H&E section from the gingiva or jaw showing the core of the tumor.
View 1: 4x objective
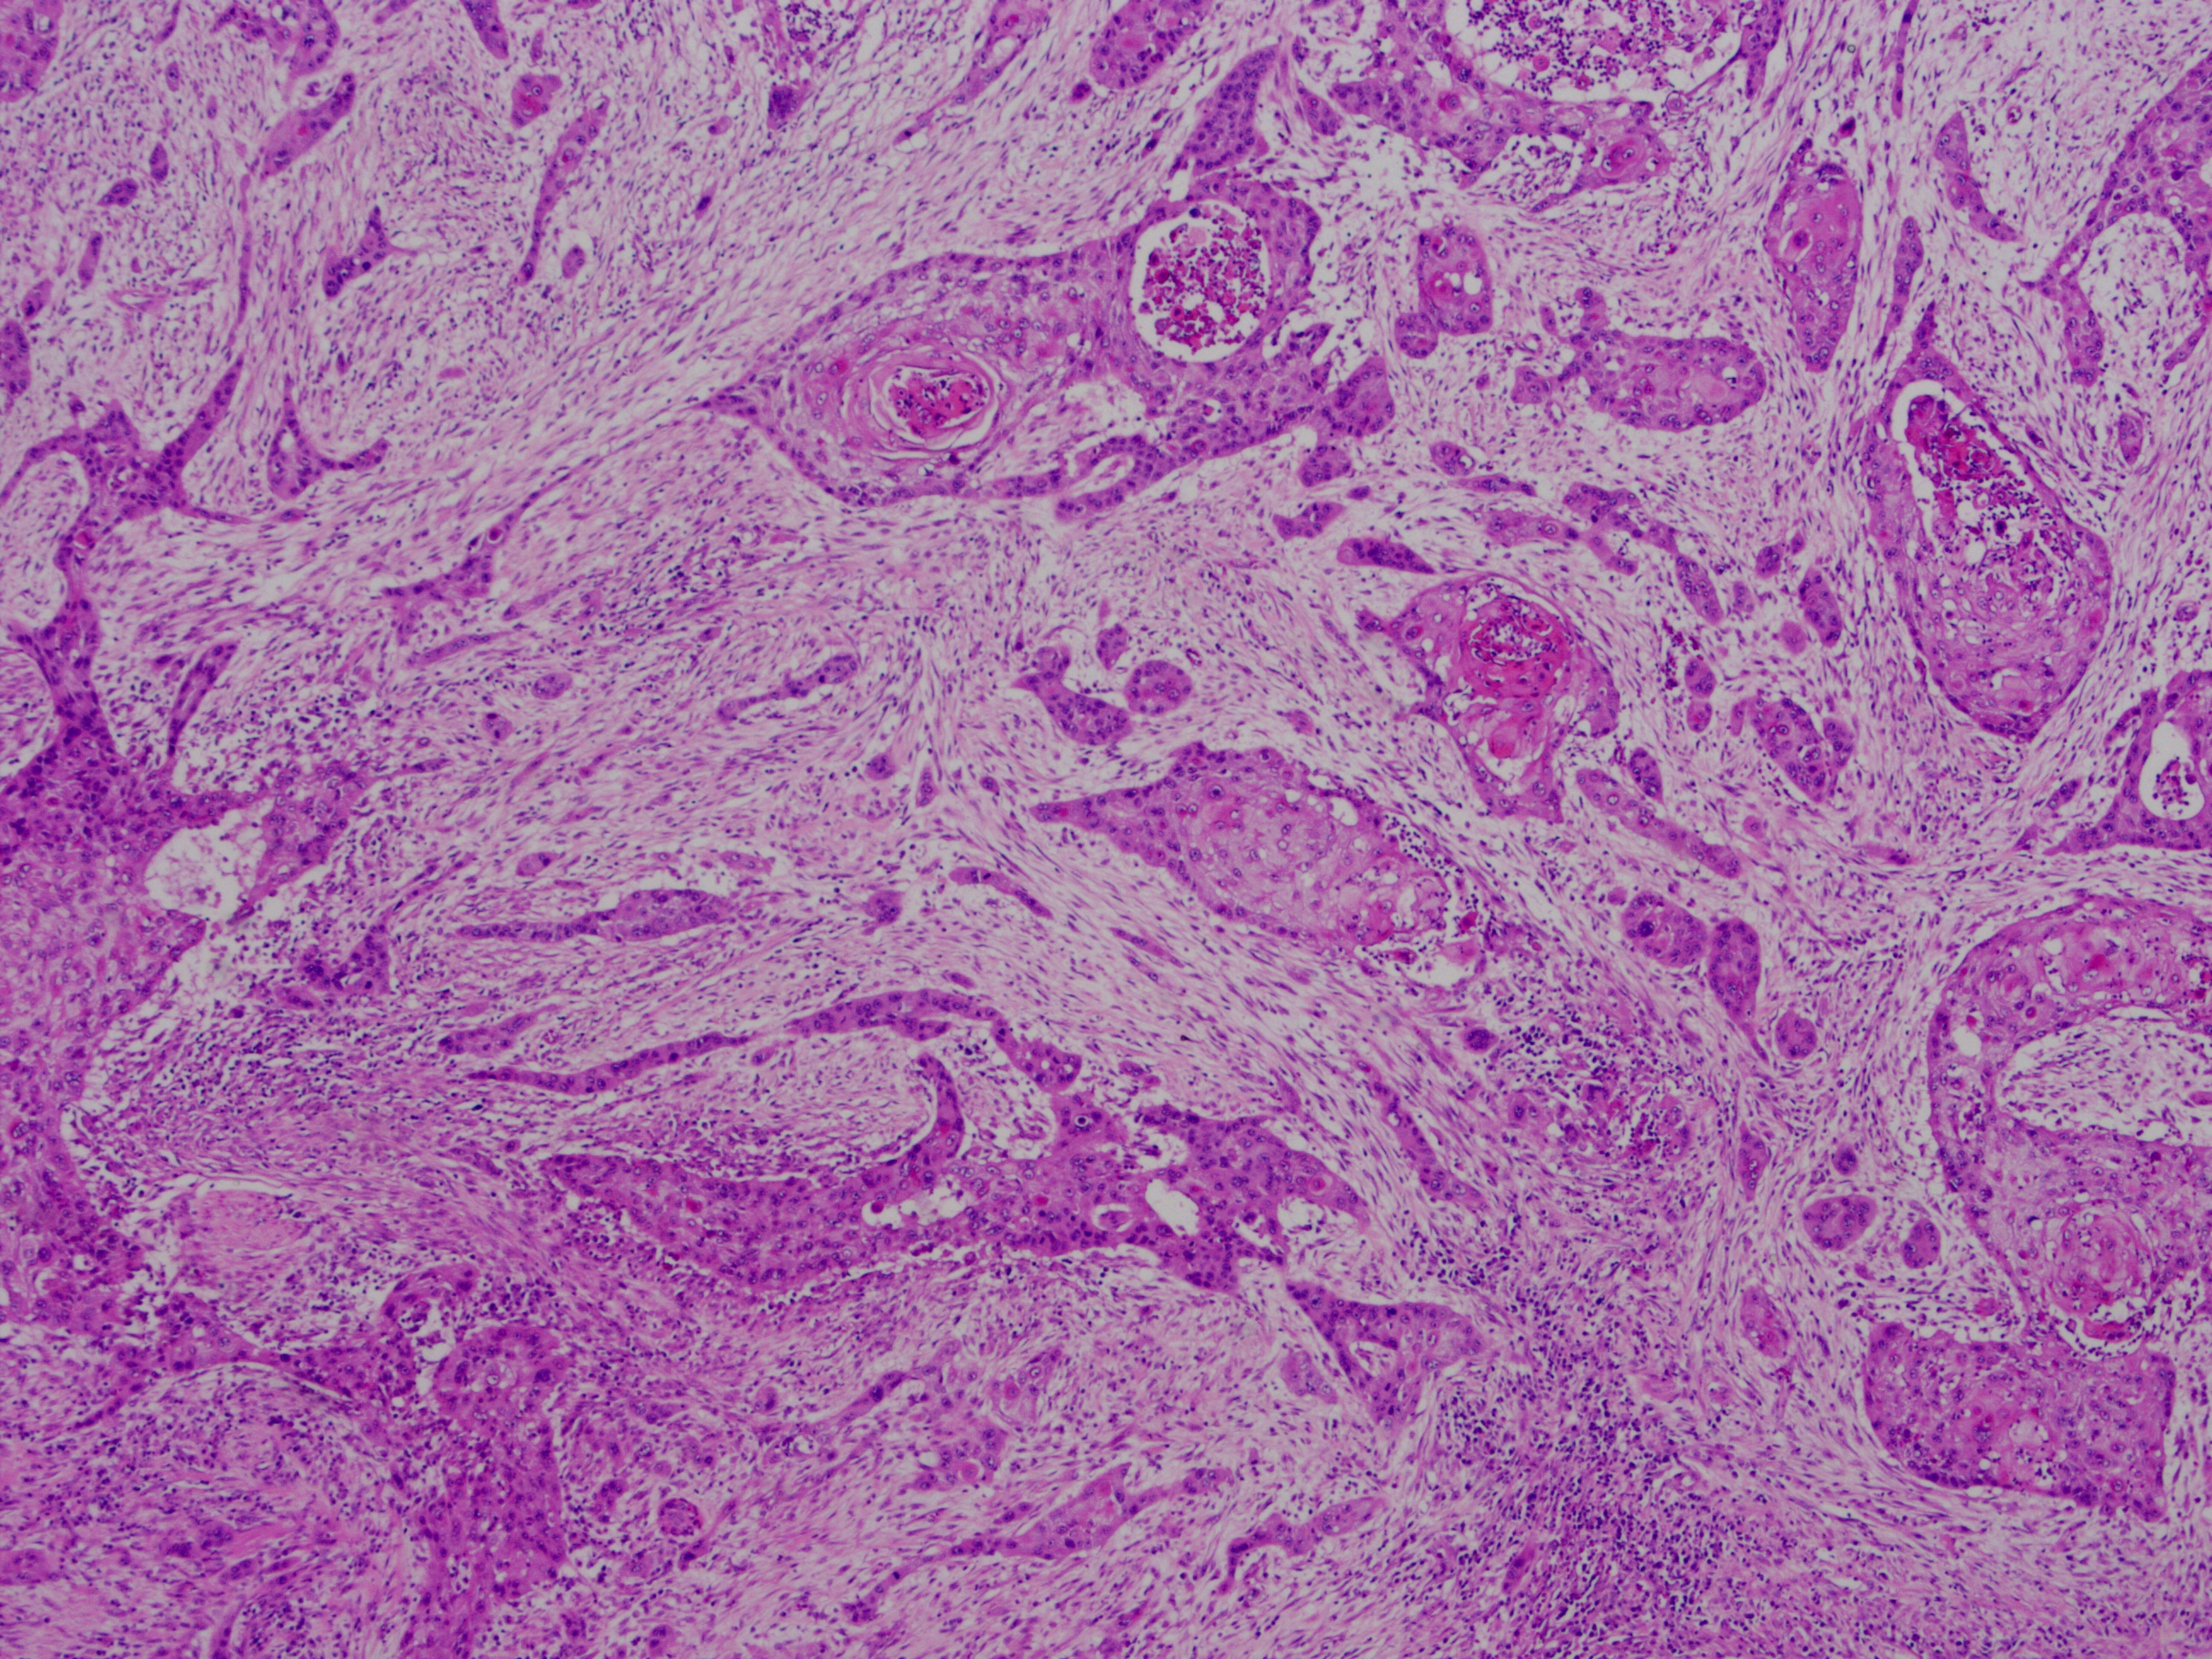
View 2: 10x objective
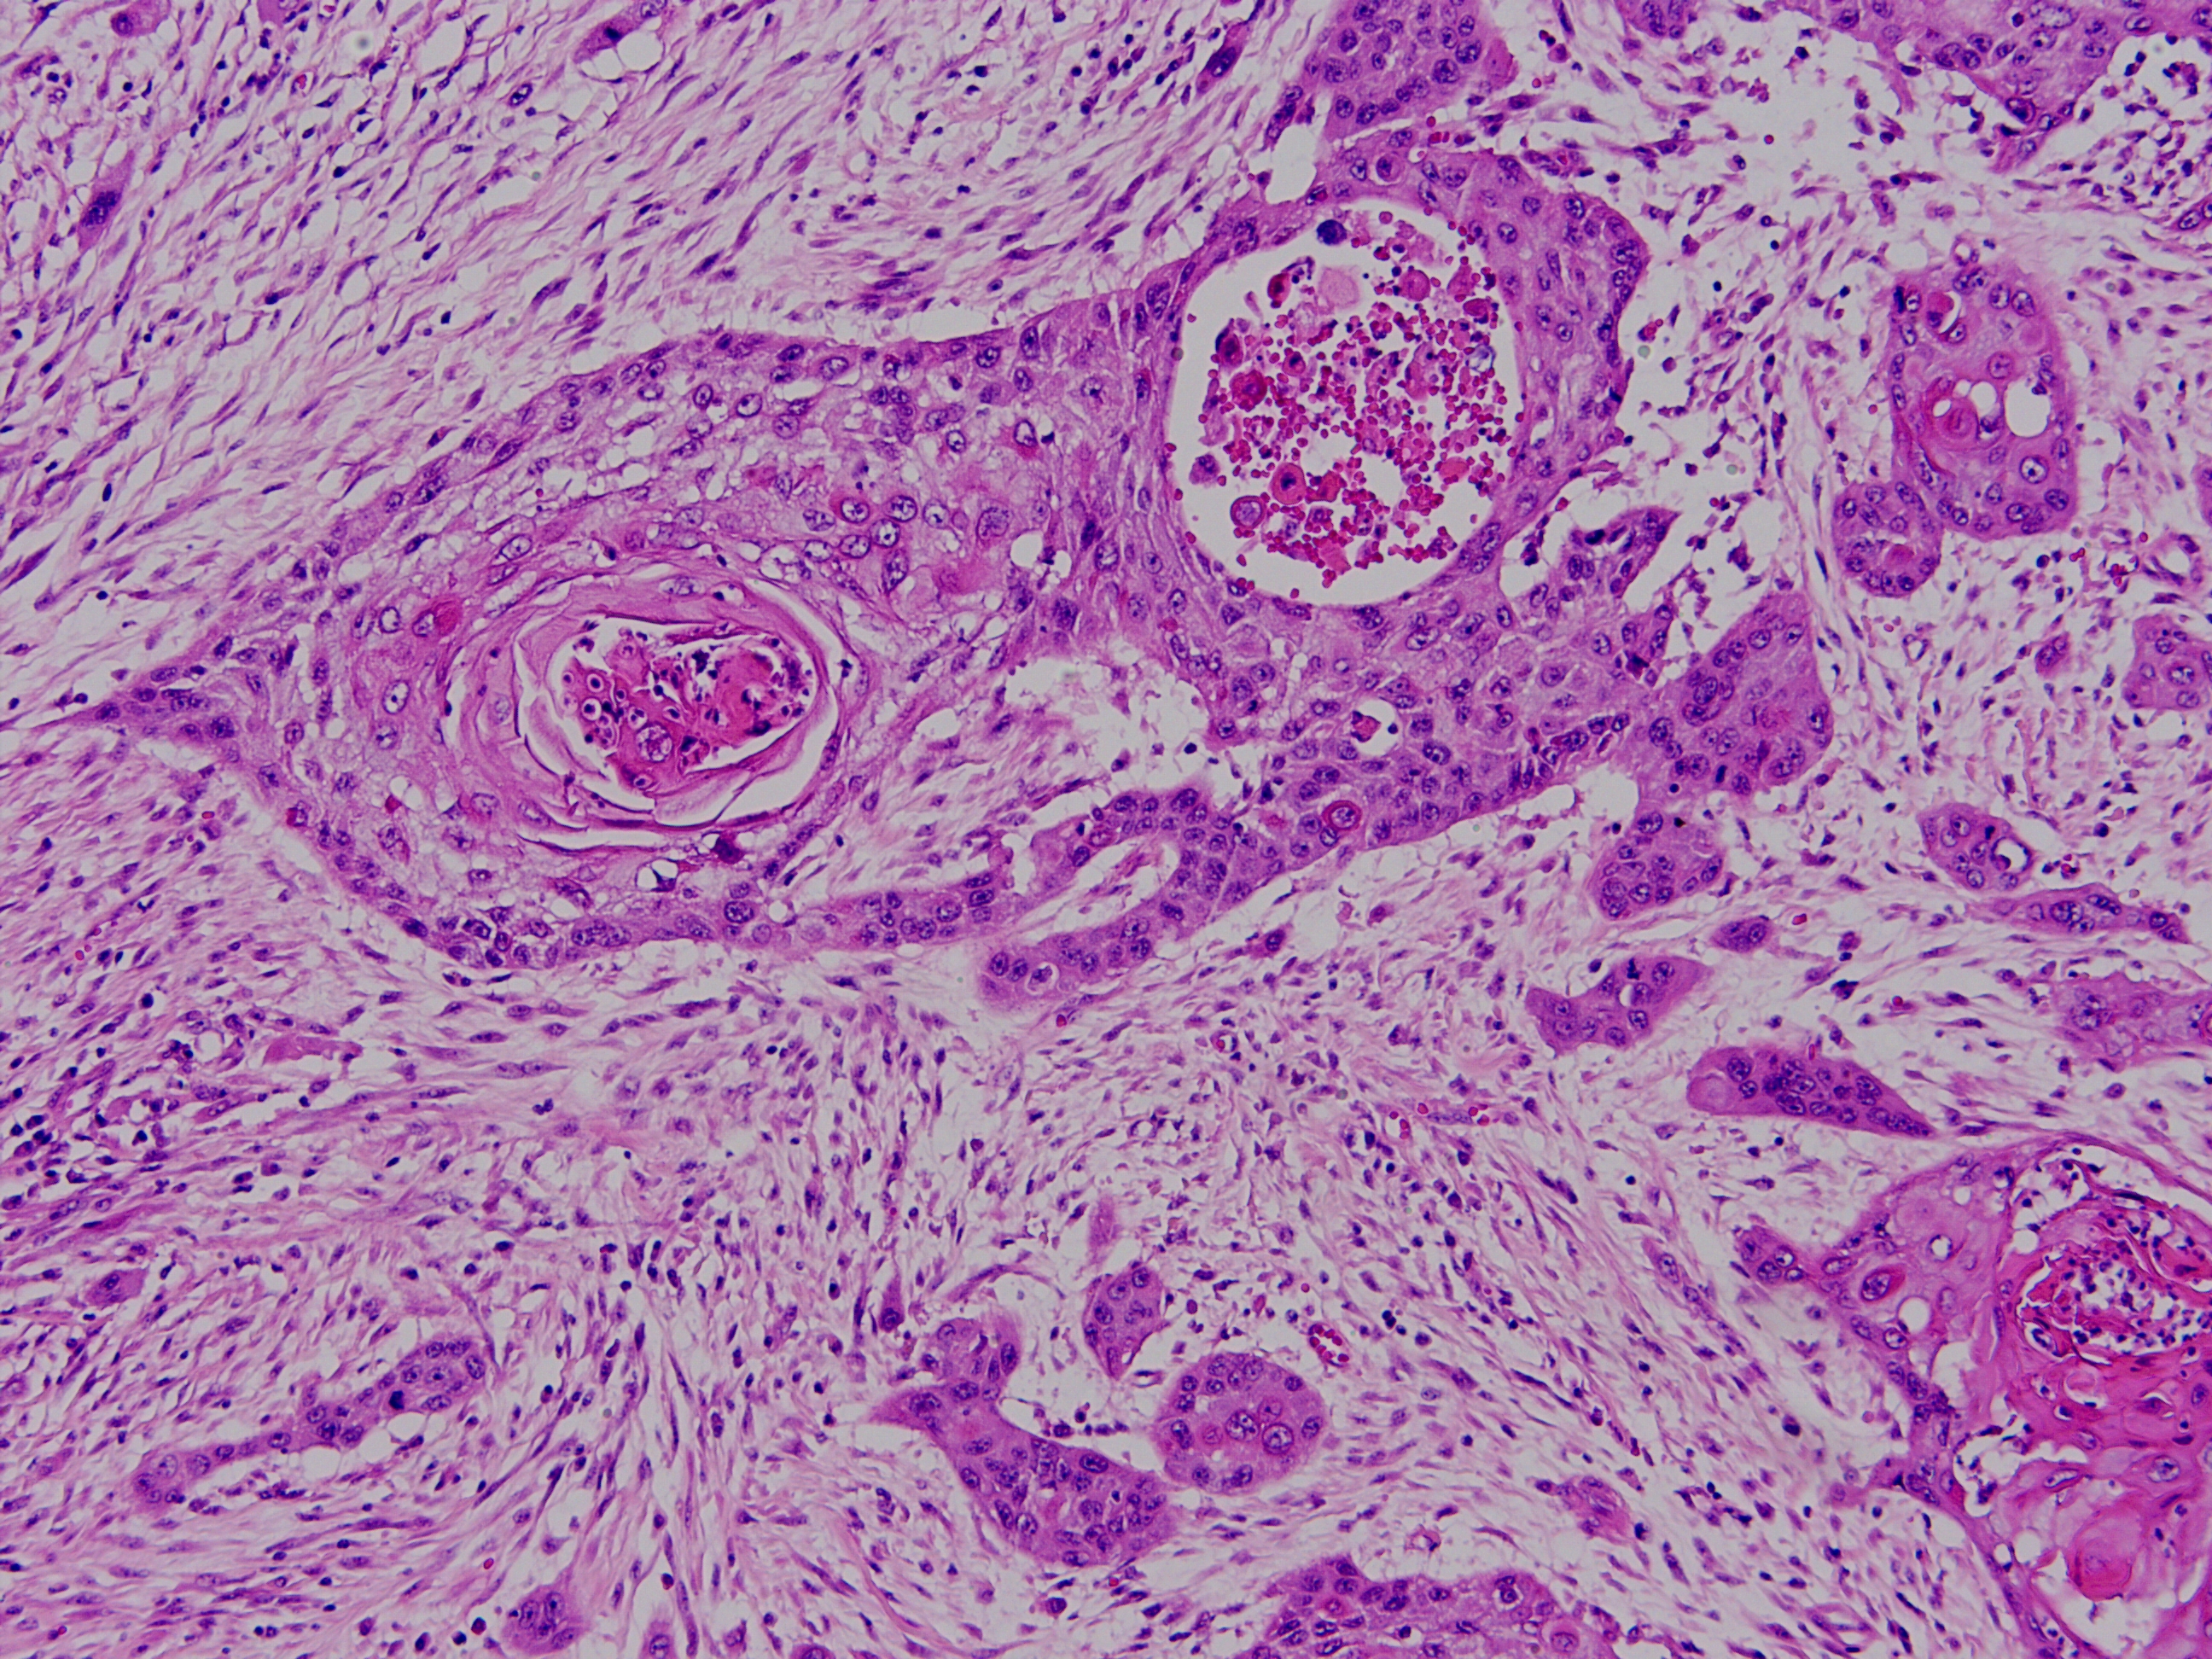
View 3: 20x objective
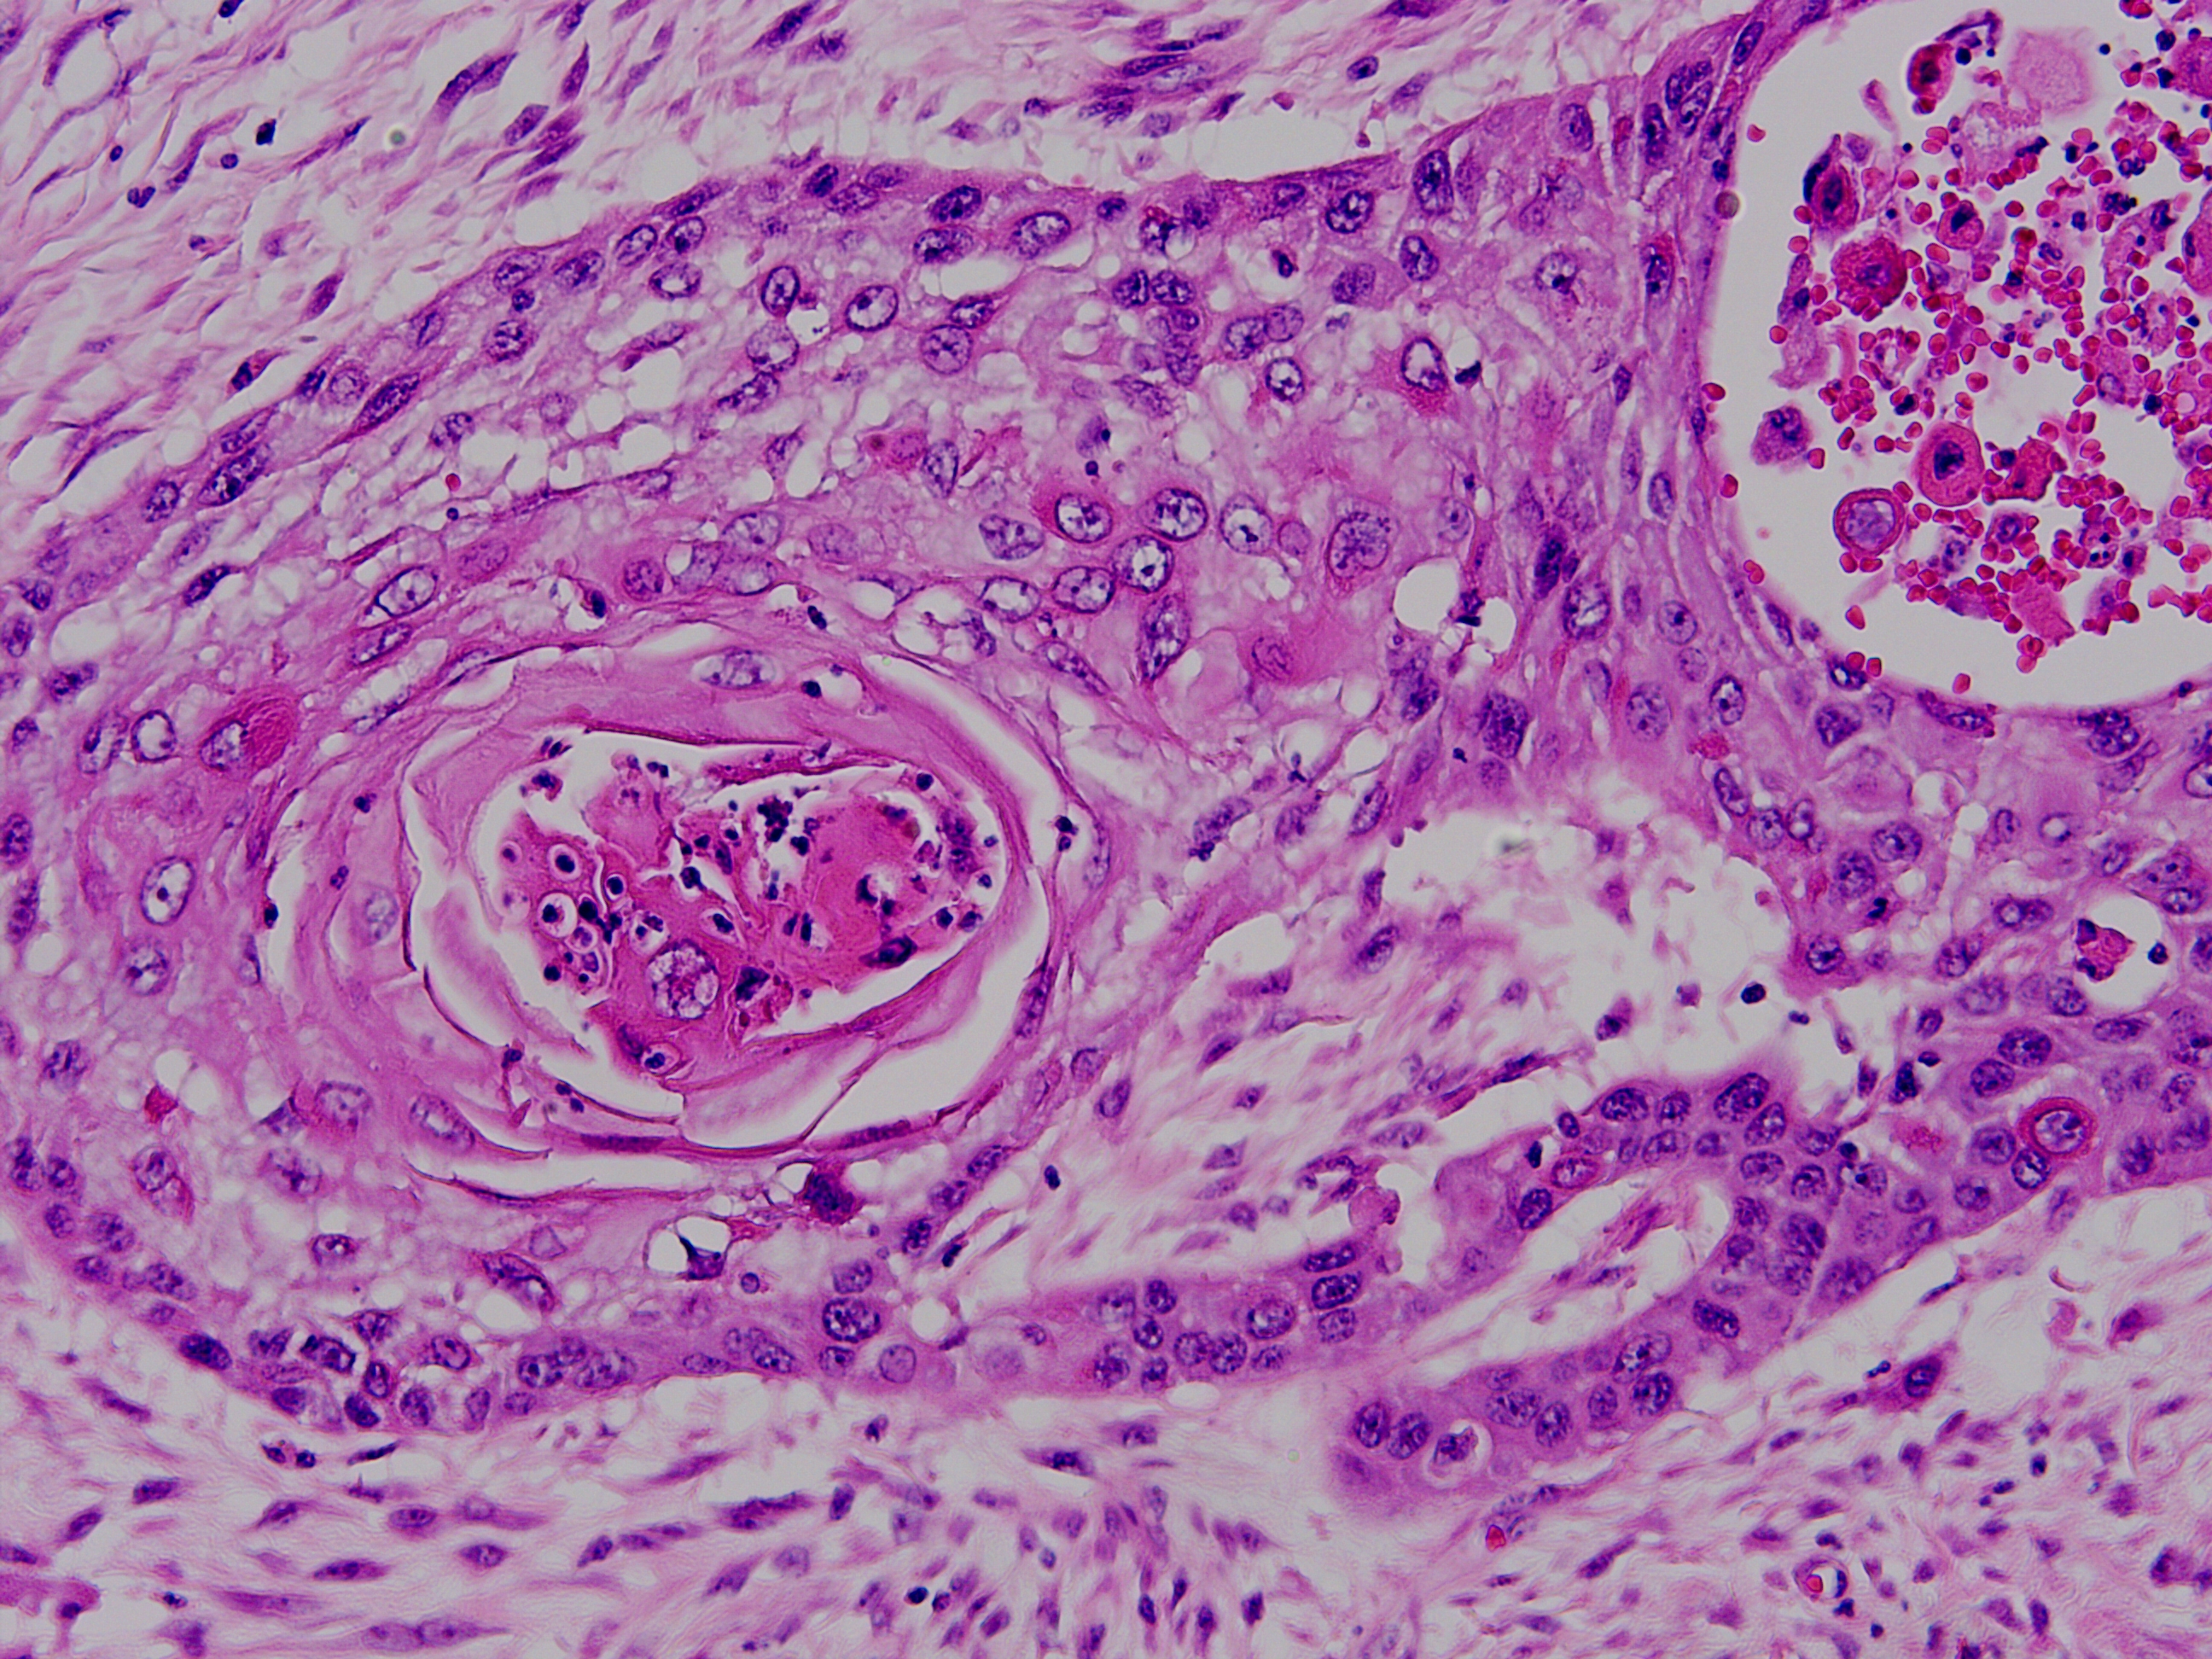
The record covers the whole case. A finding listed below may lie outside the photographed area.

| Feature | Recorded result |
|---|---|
| Diagnosis | oral squamous cell carcinoma |
| Histologic grade | moderately differentiated |
| Perineural invasion | none recorded |
| Vascular invasion | none recorded |
| Regional lymph node metastasis | yes |
| Resection margin | negative |